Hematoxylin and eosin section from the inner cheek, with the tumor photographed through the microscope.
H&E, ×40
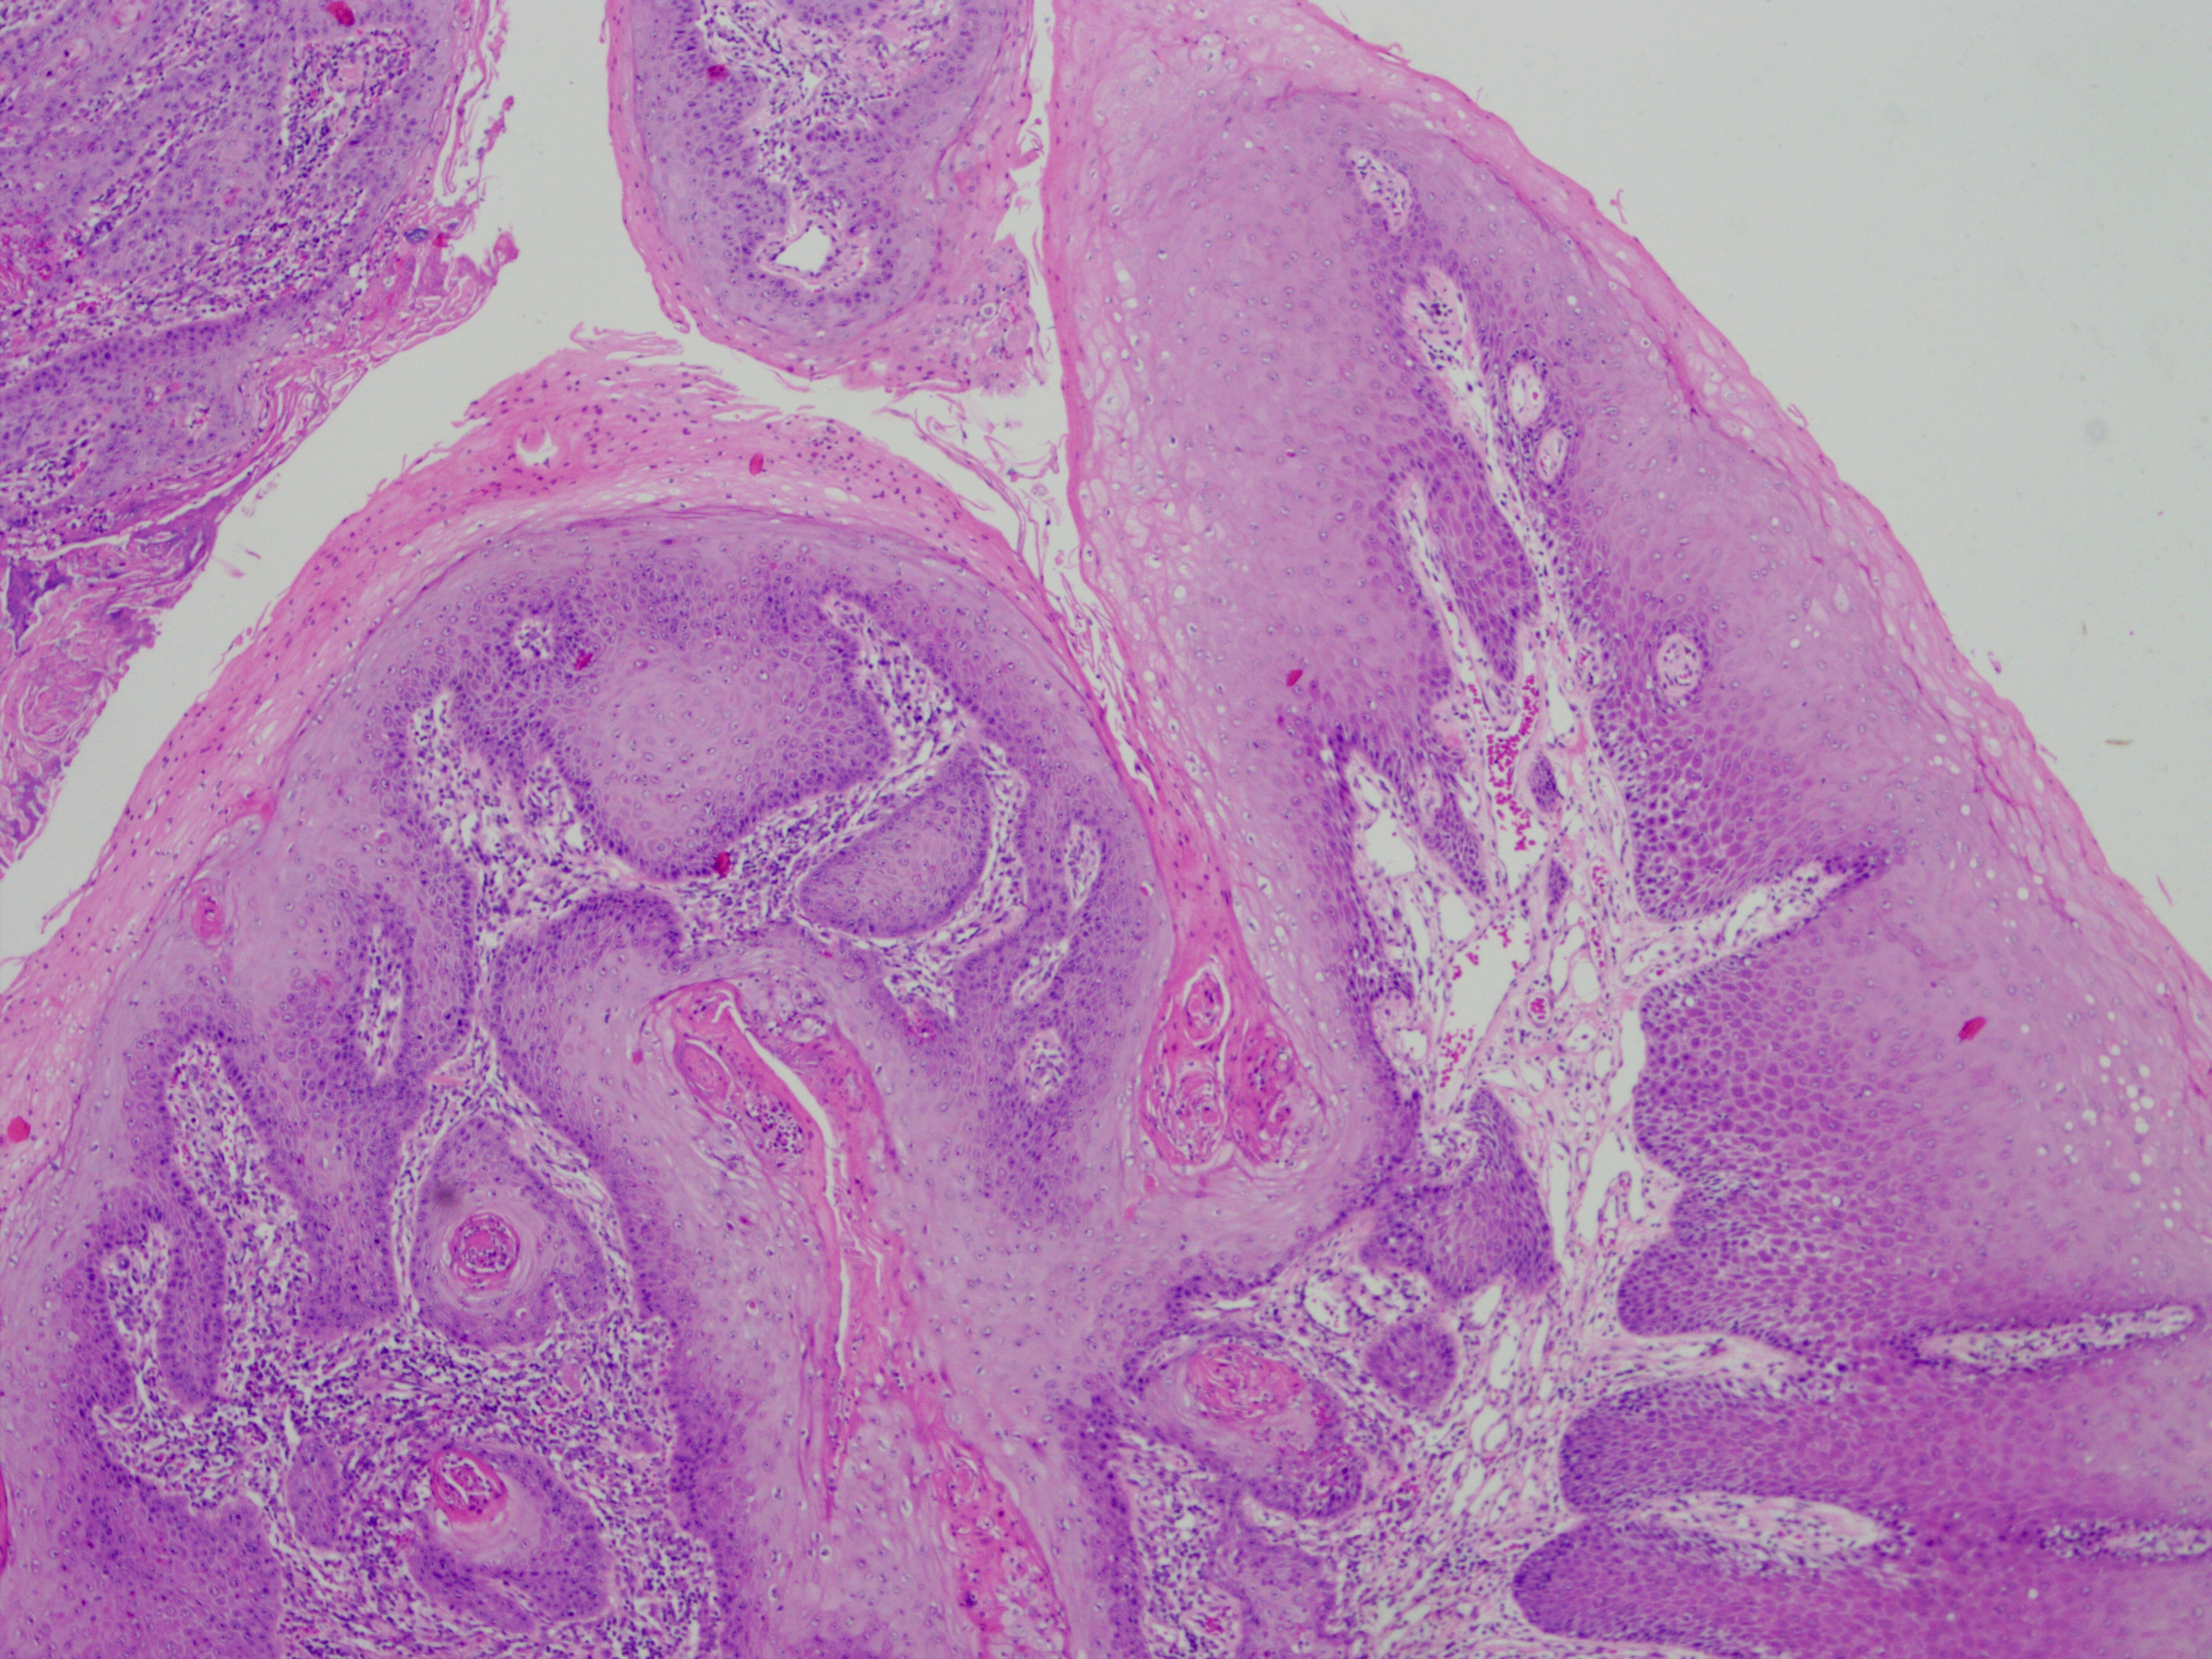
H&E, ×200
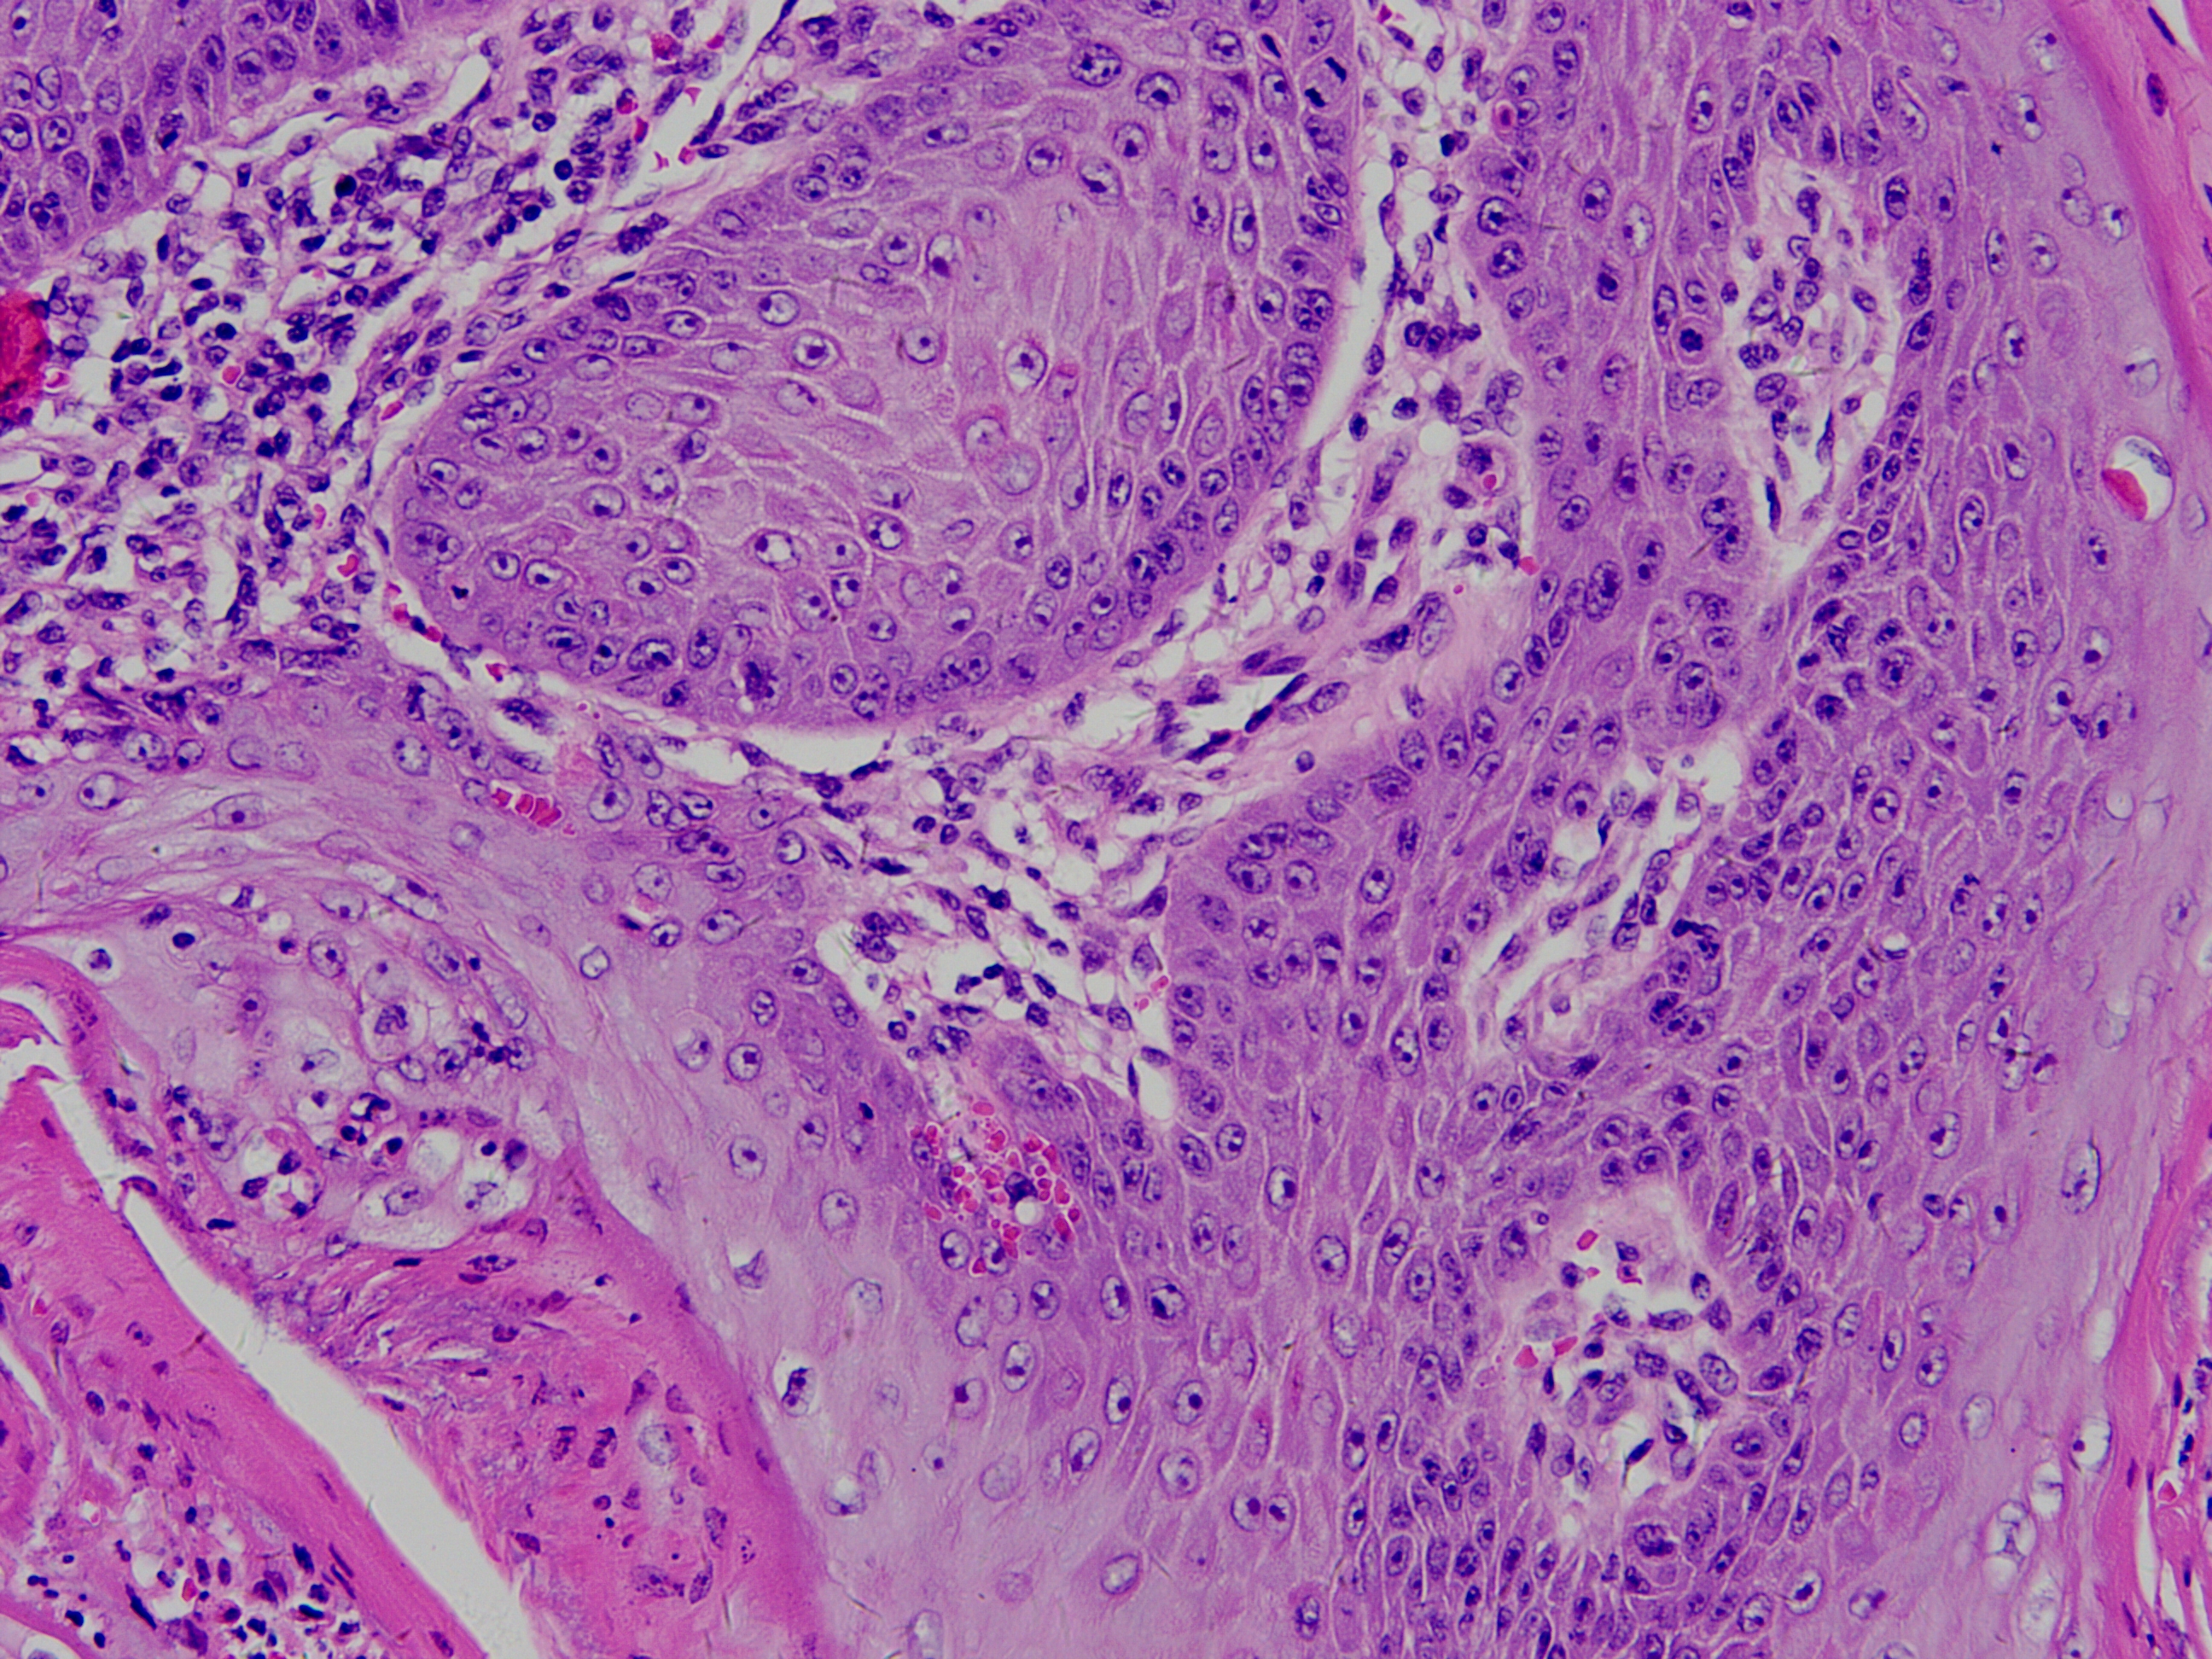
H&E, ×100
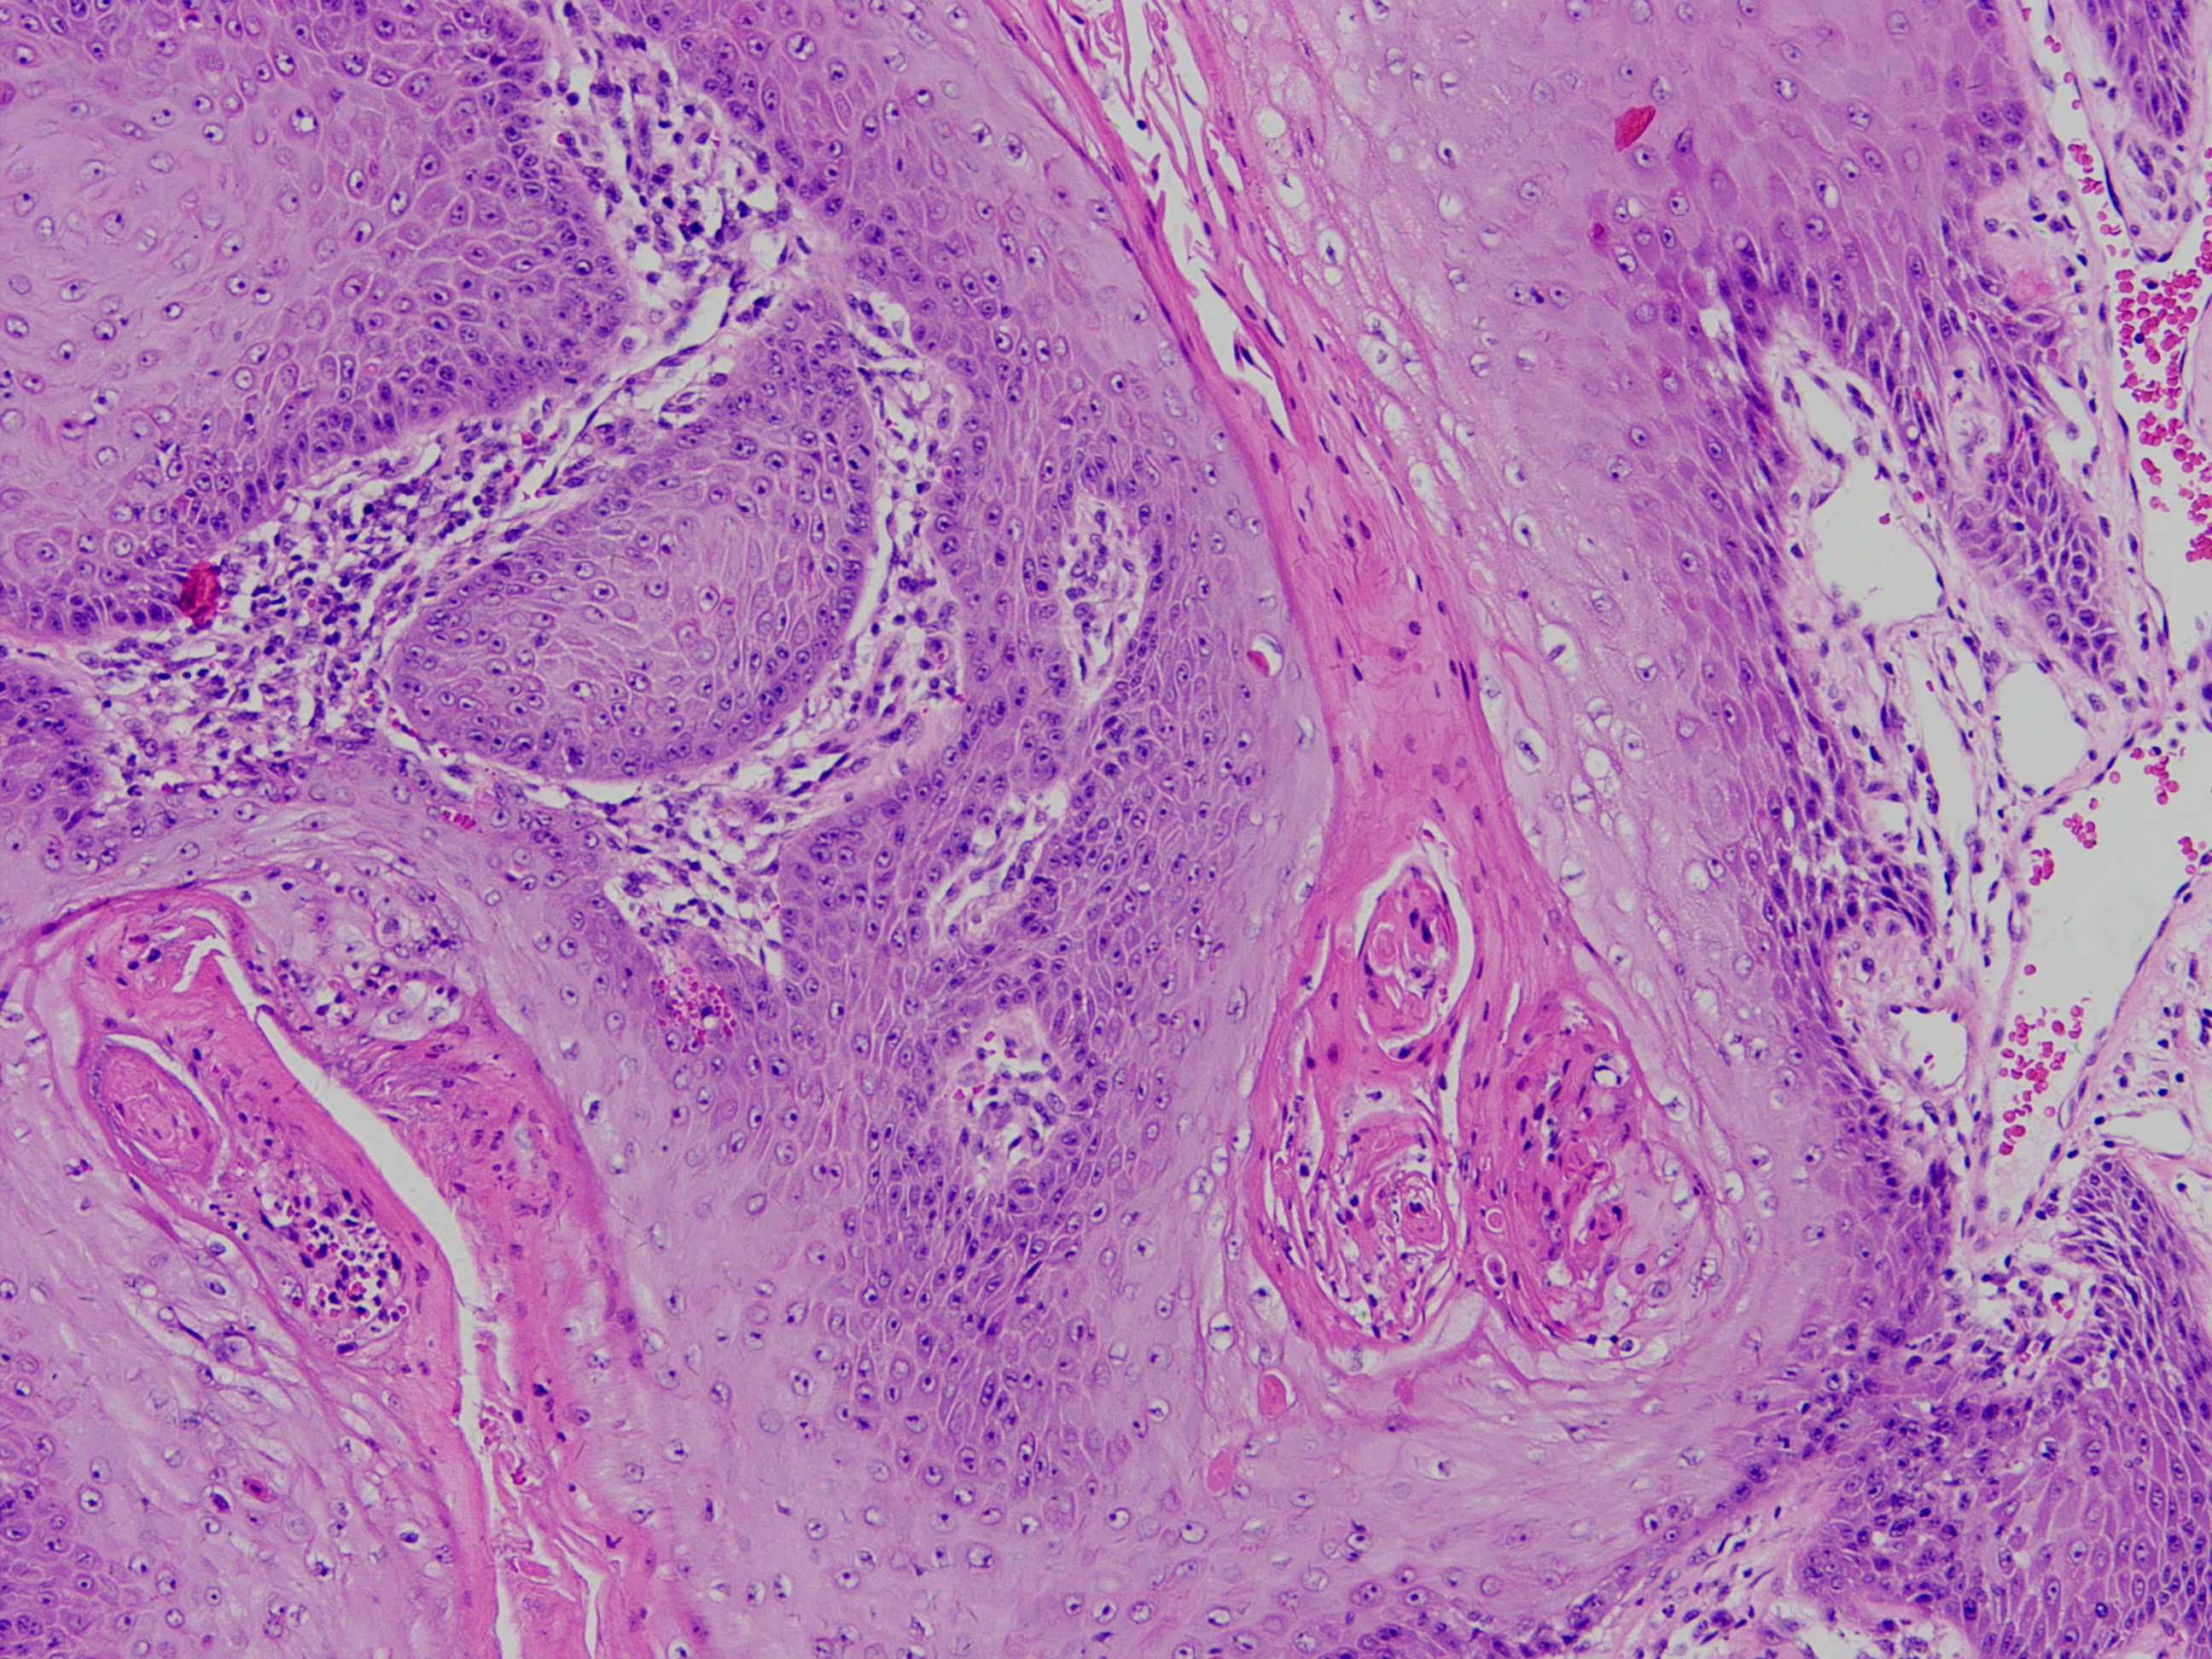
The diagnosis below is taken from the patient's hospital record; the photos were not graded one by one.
Diagnosis: squamous cell carcinoma
Histologic grade: moderately differentiated